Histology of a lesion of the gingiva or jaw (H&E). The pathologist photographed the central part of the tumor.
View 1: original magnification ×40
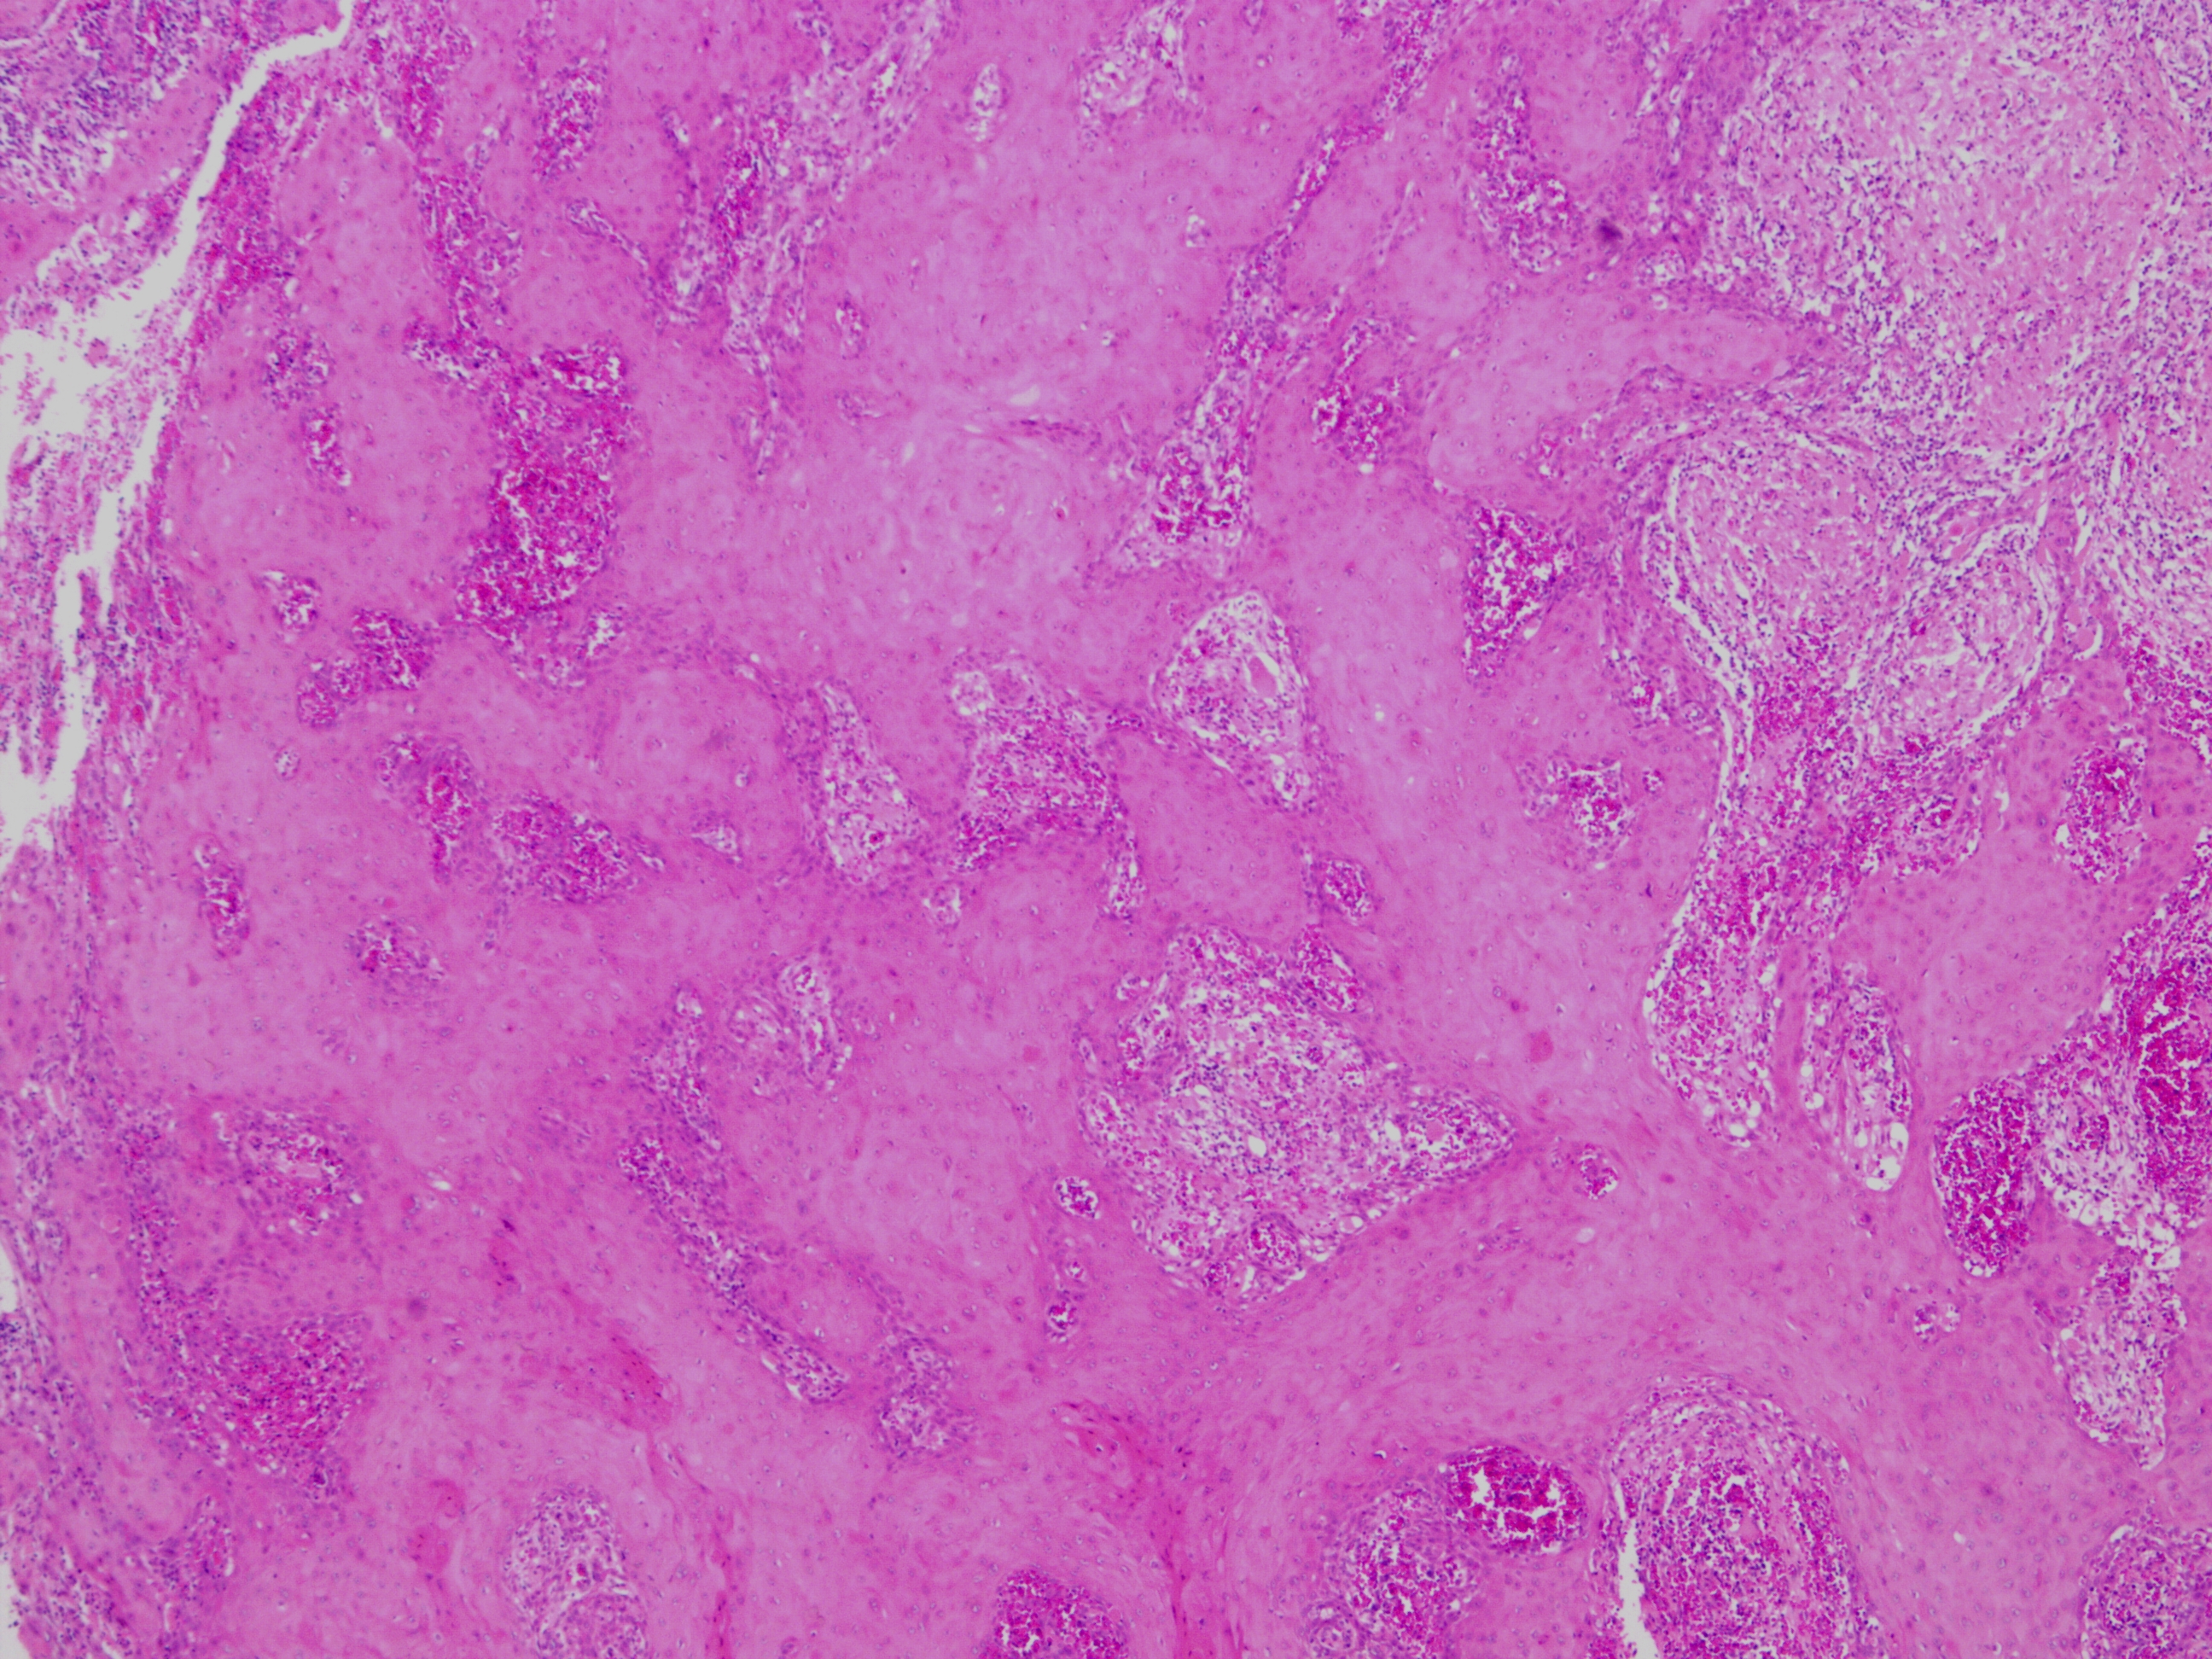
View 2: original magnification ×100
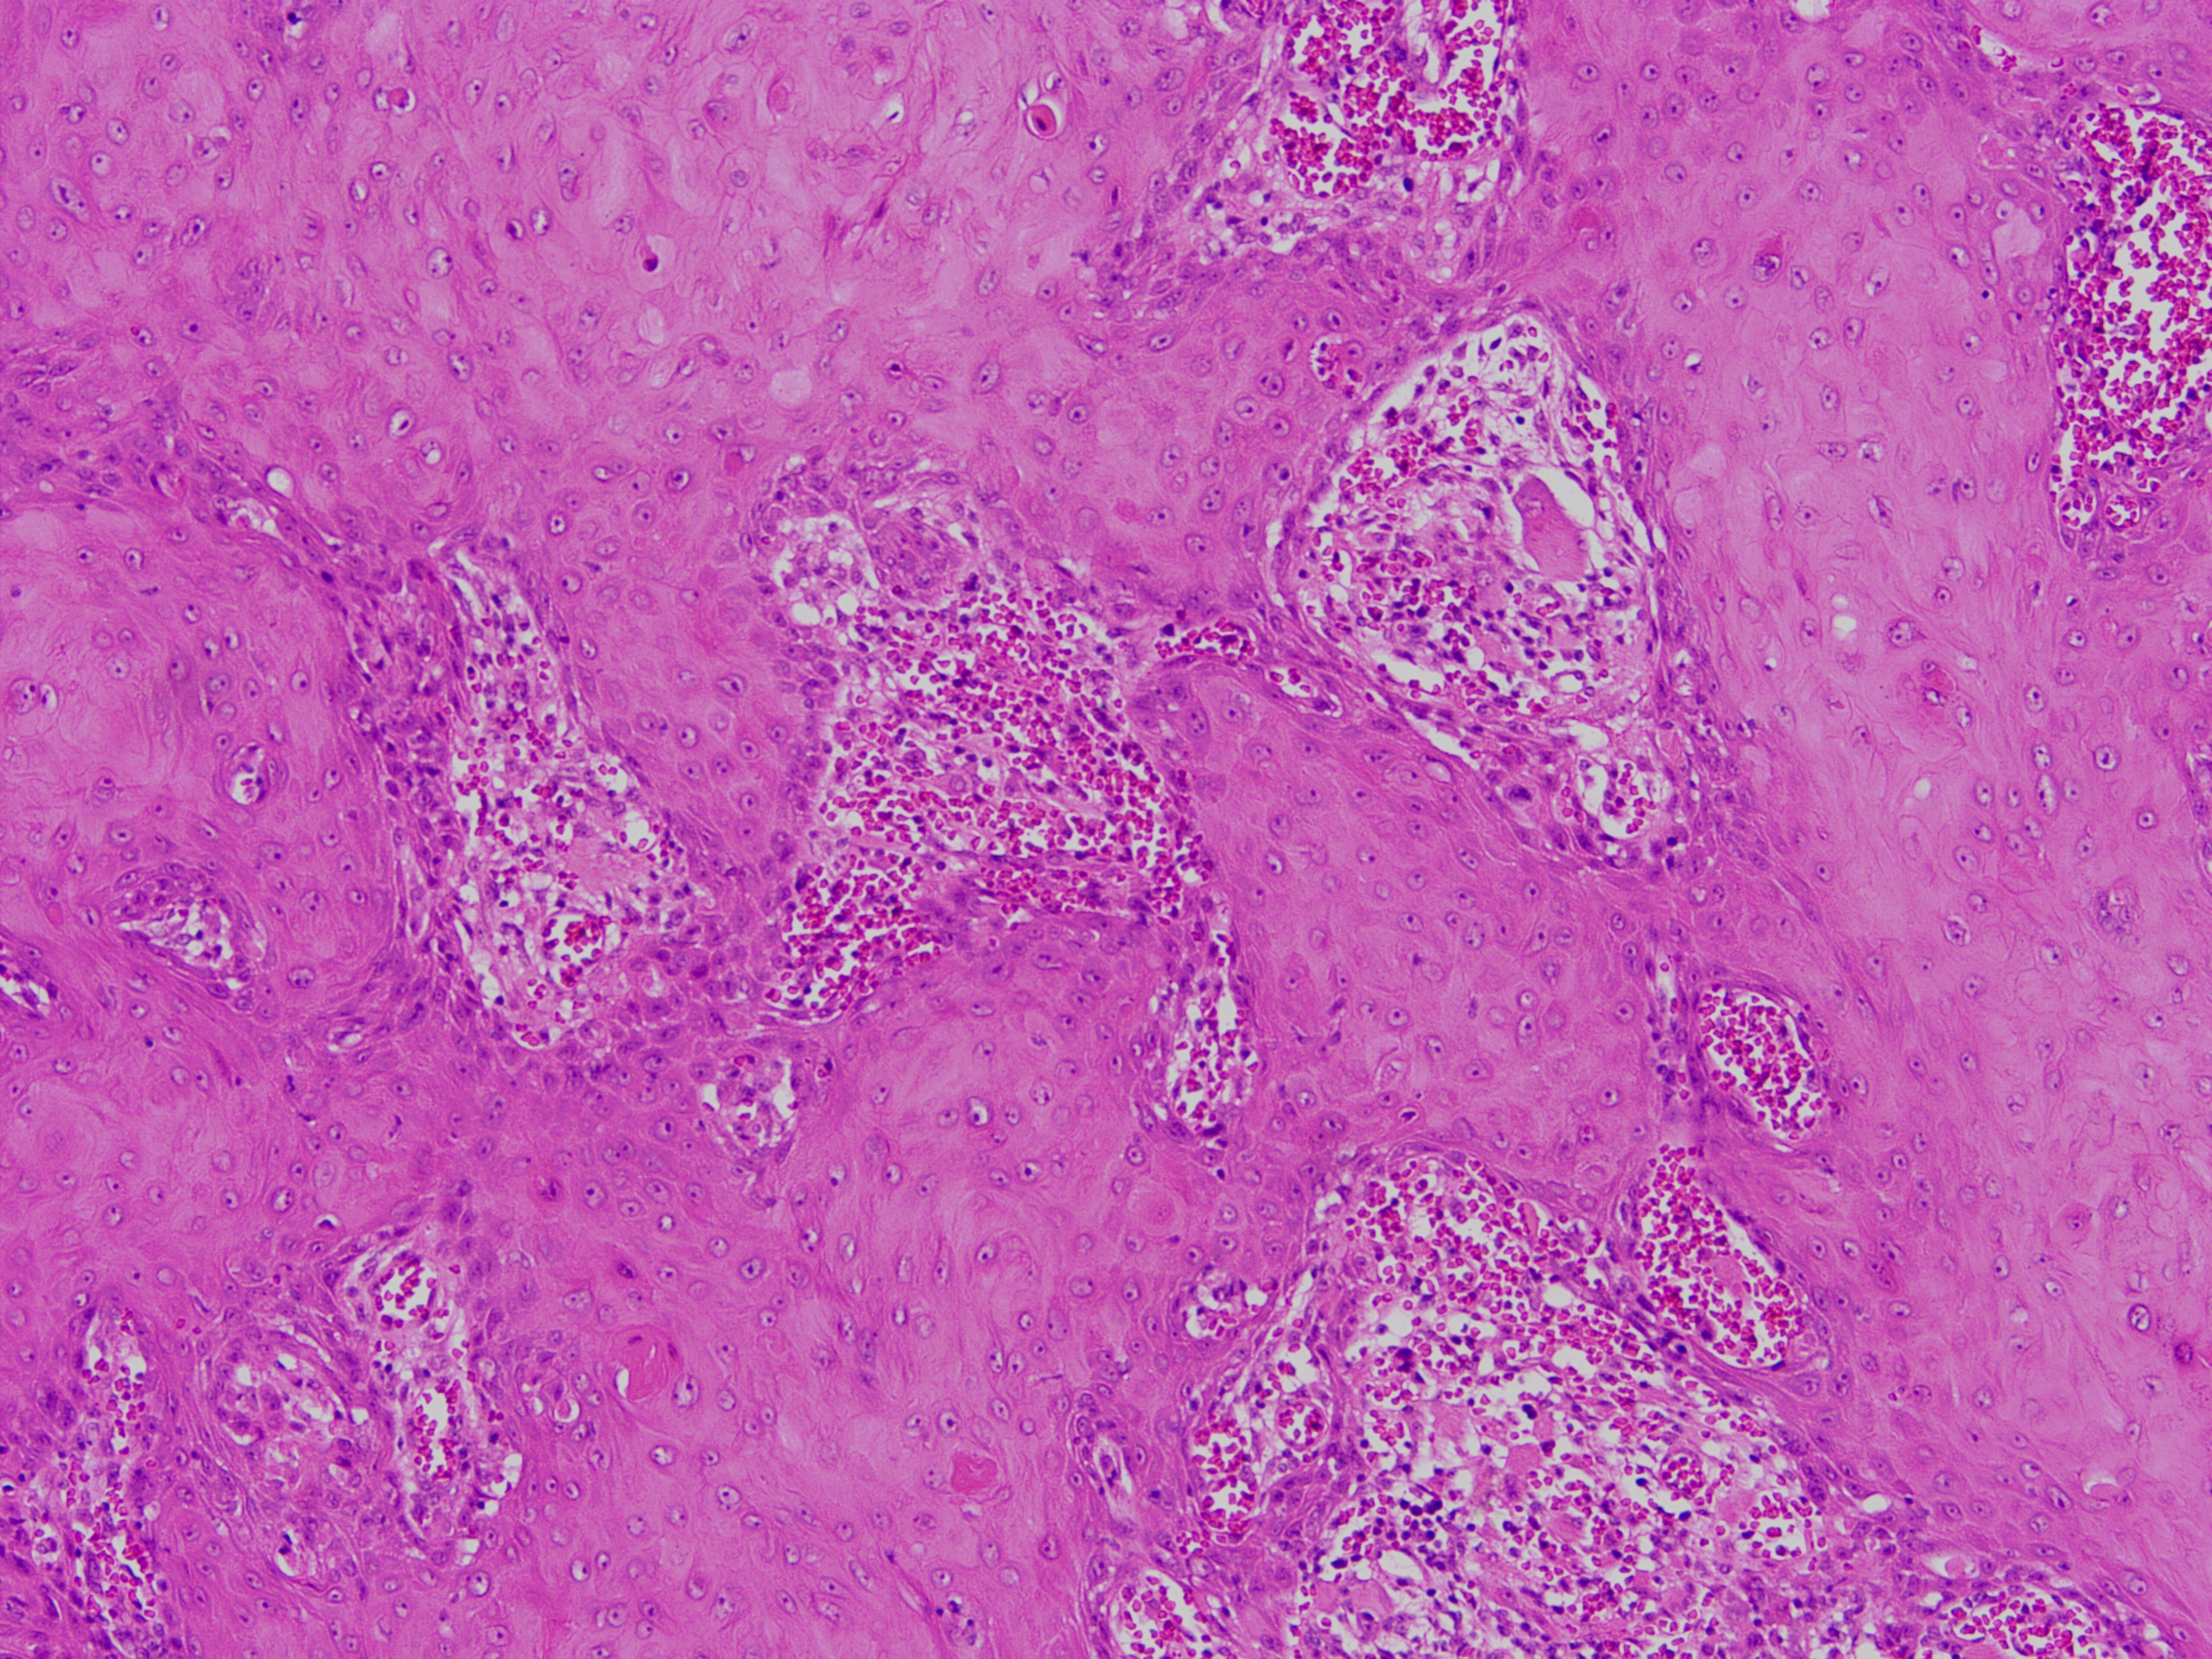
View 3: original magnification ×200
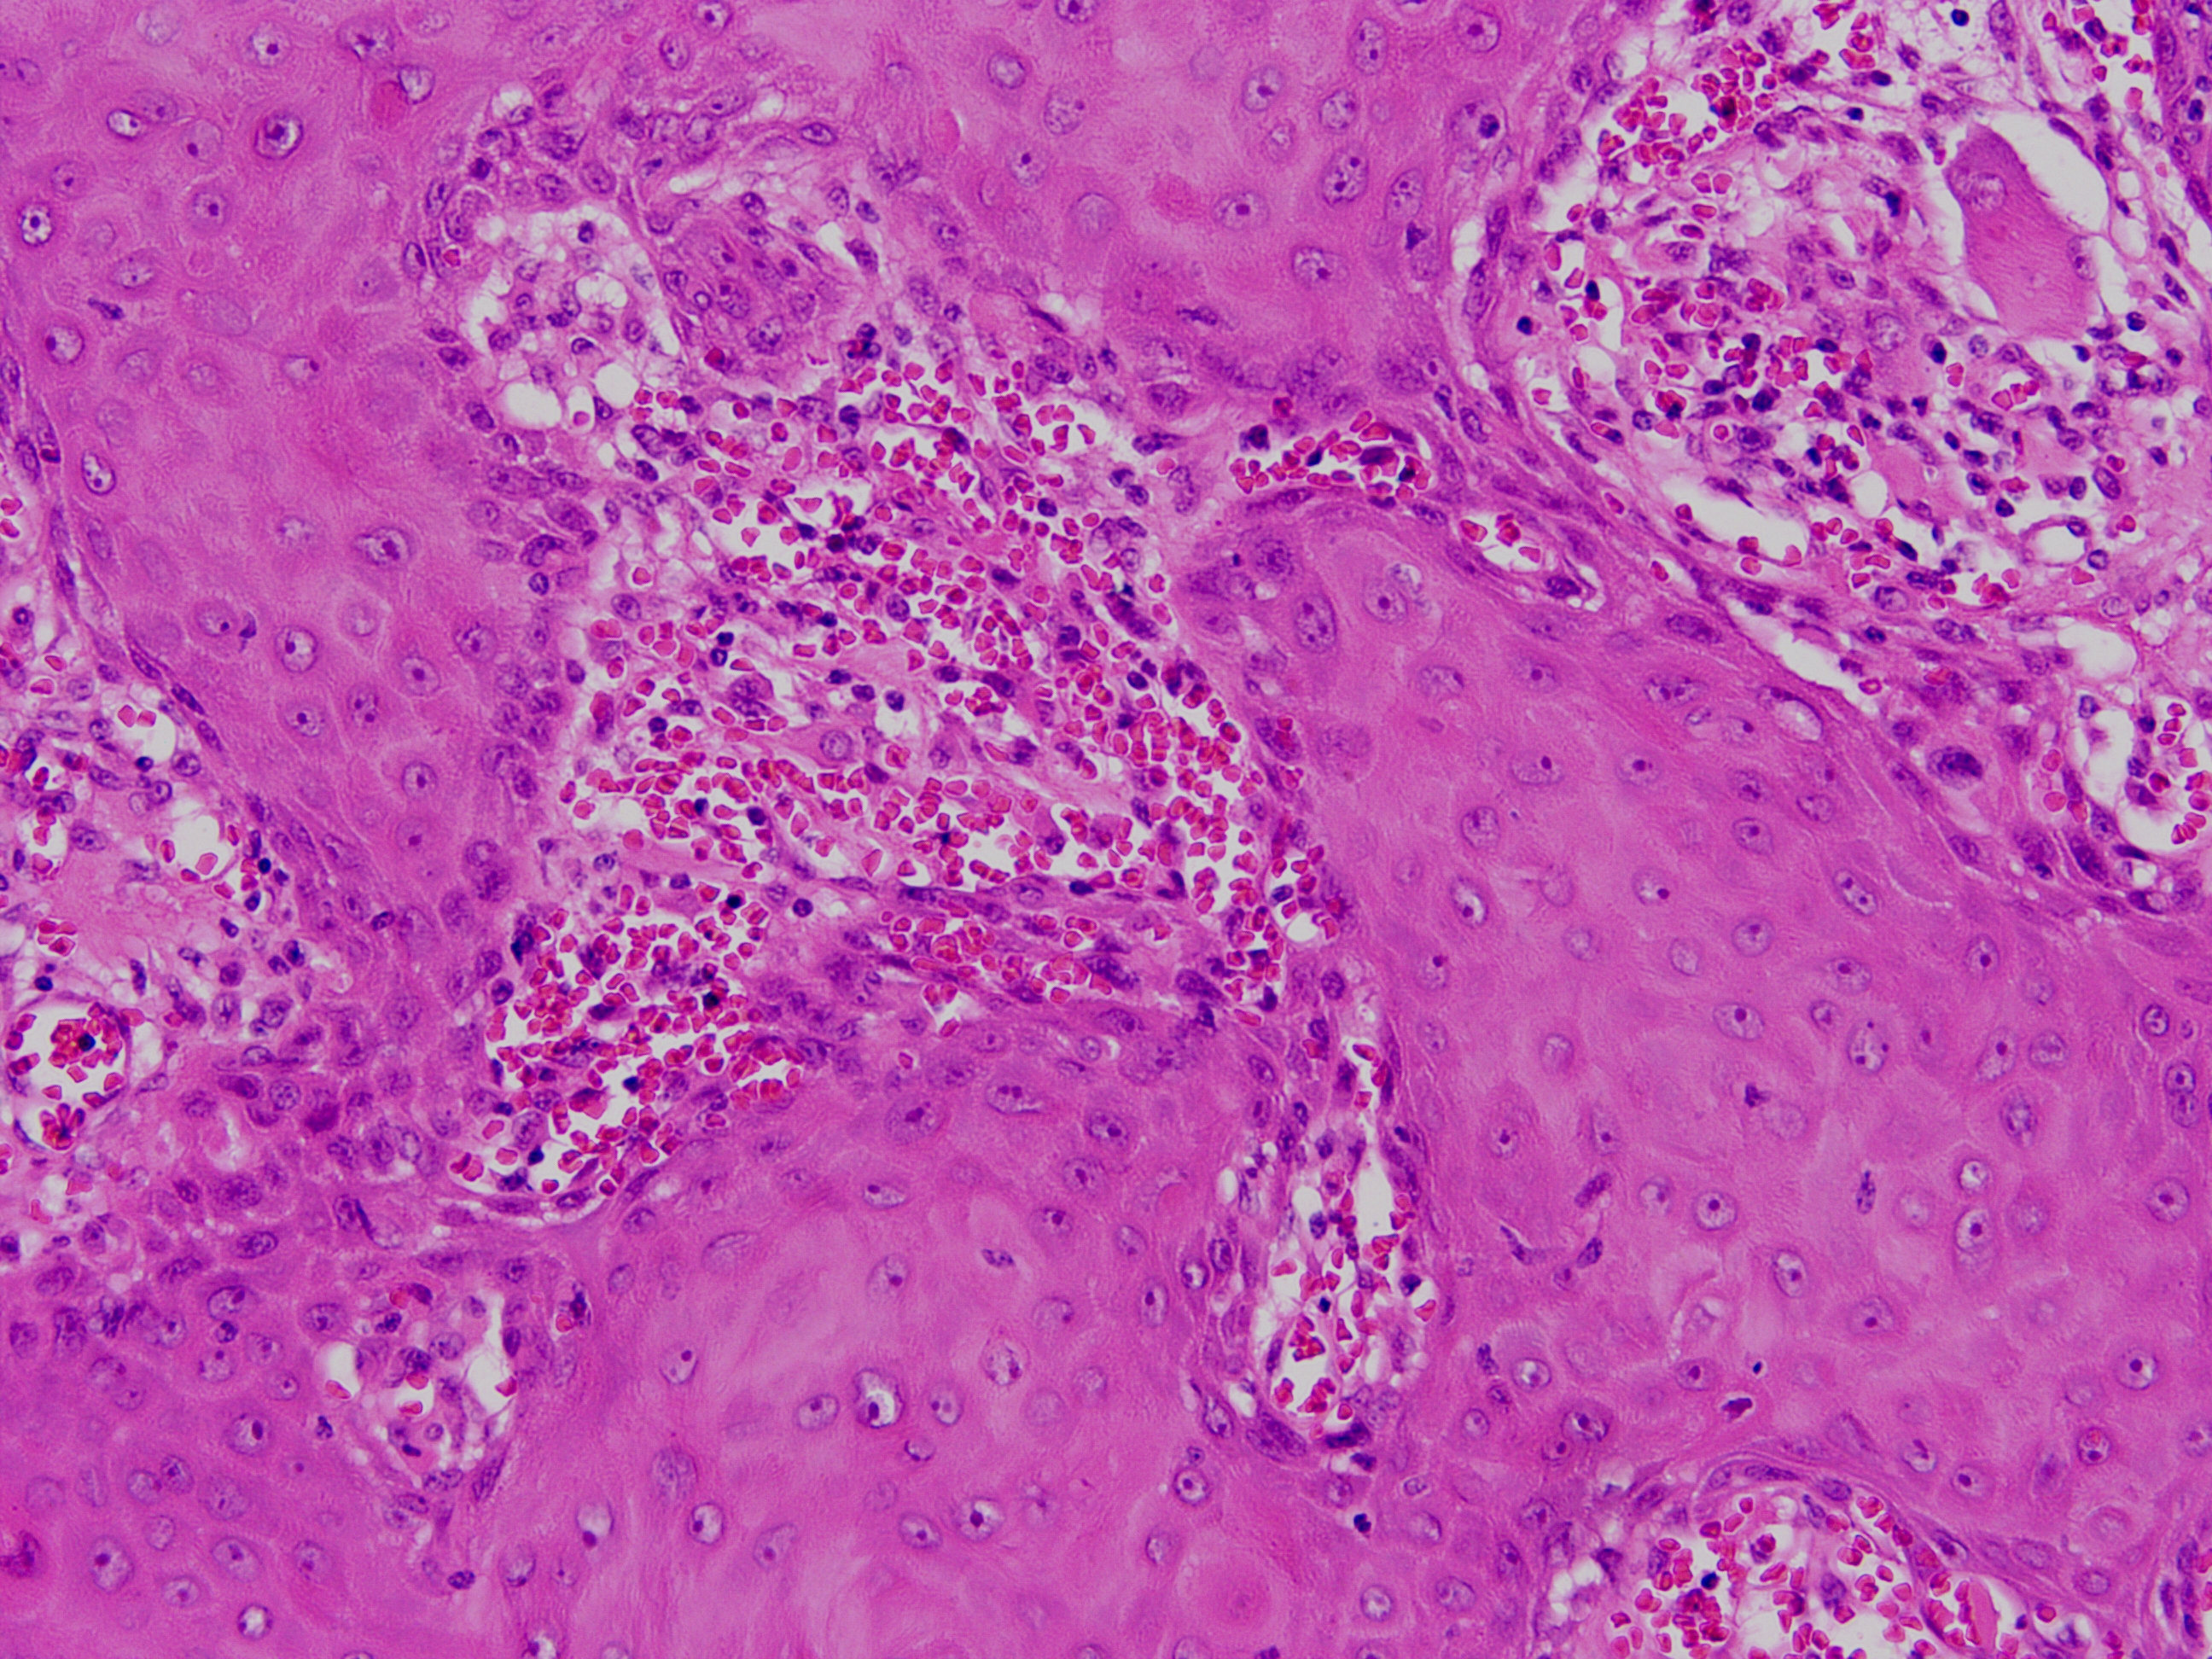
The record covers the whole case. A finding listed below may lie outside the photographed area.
The recorded diagnosis is well differentiated squamous cell carcinoma of the gingiva or jaw. The patient's record lists regional lymph node metastasis. There is no record of perineural invasion or vascular invasion. The surgical margin was recorded as negative.